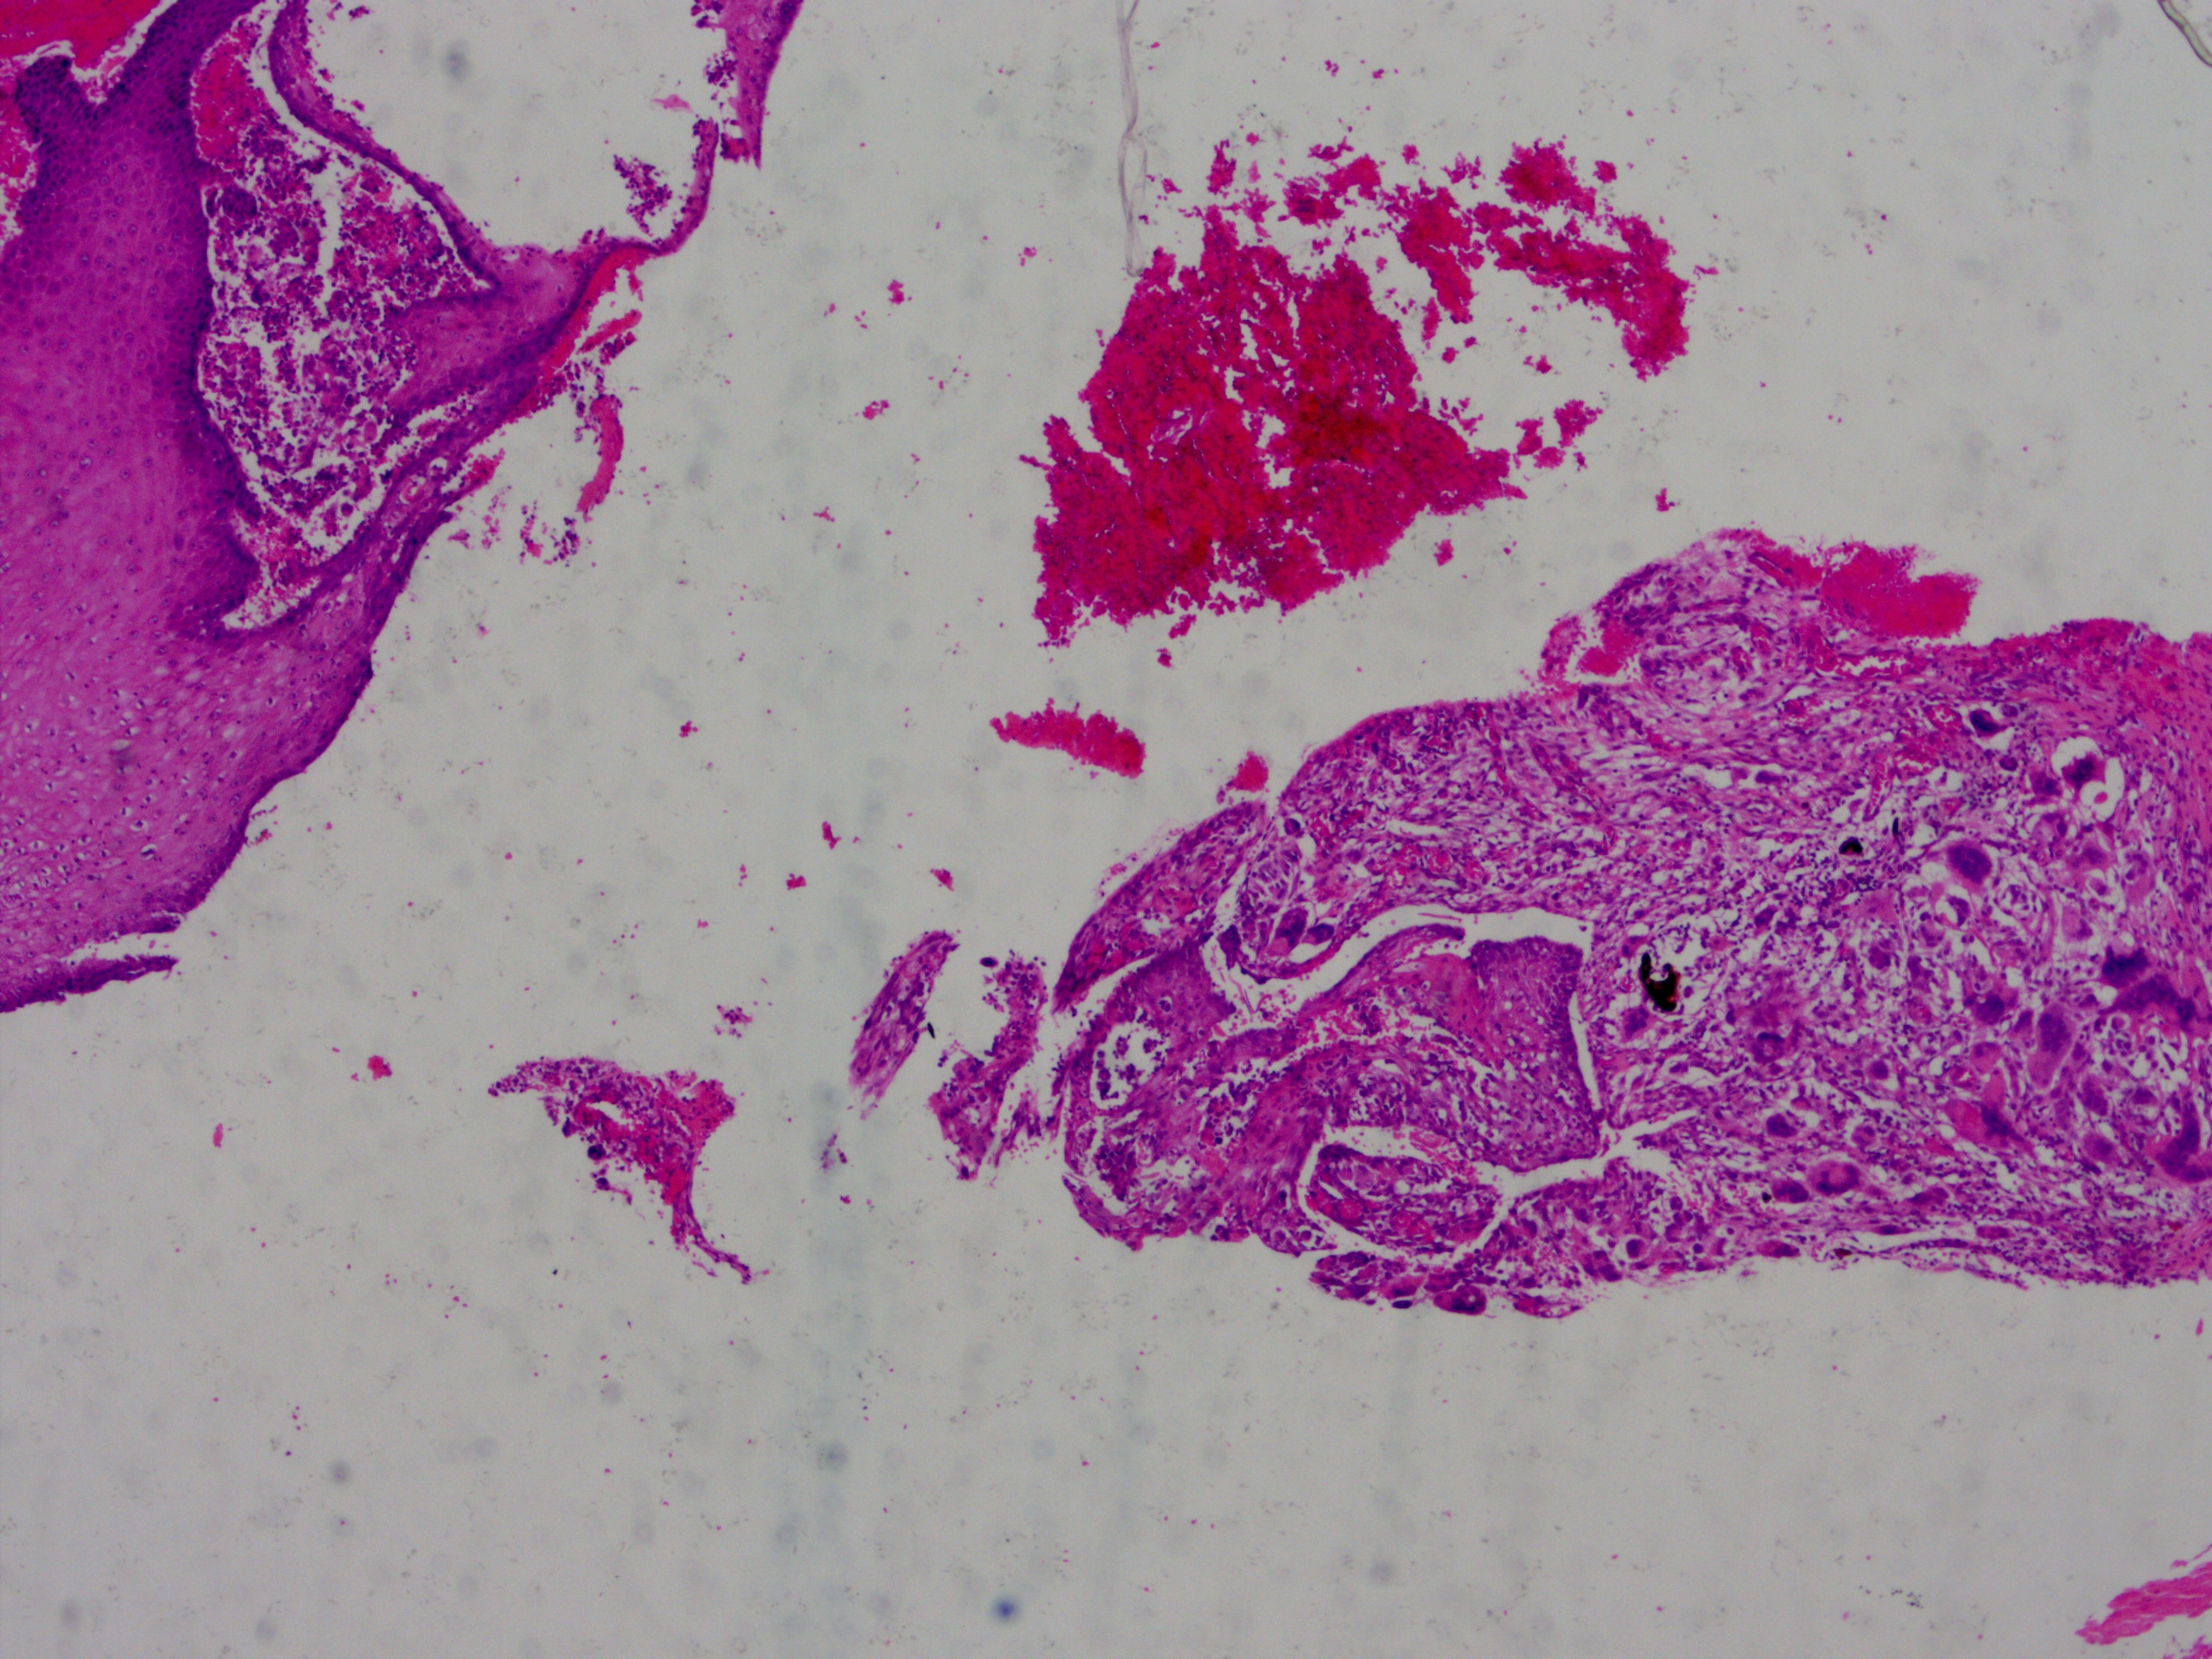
Image 1: H&E stain, ×40.
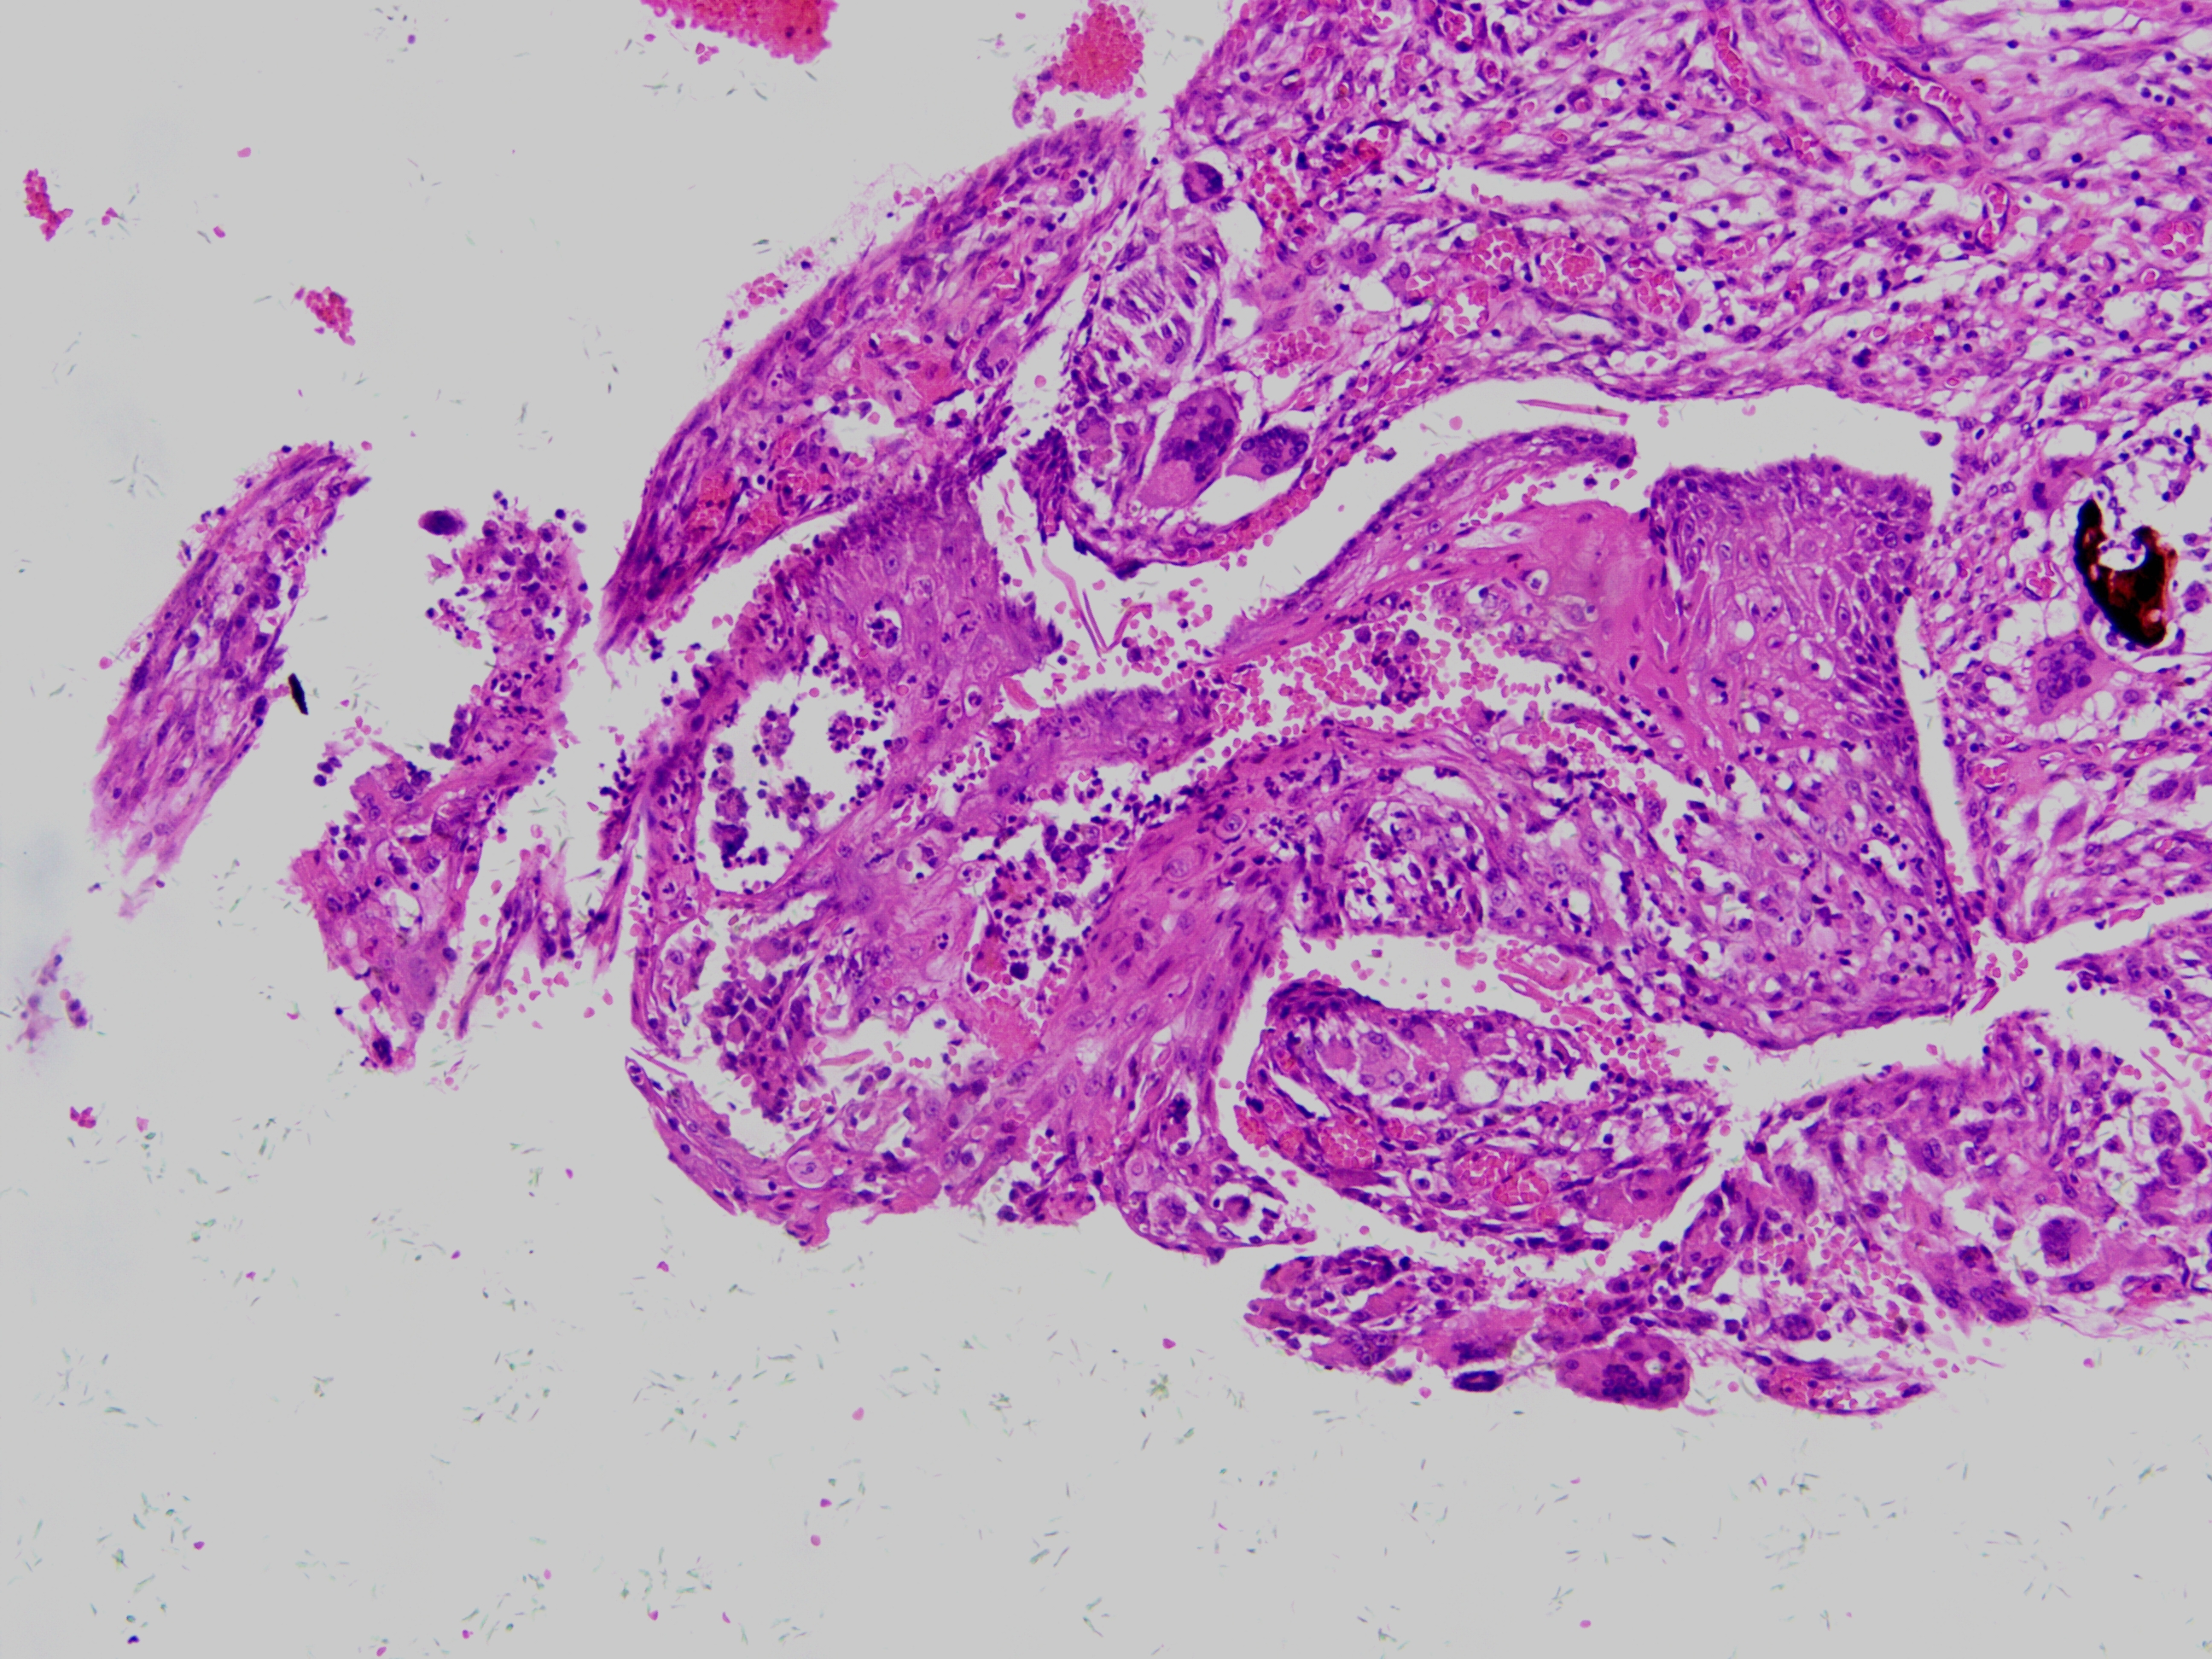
Image 2: H&E stain, ×100.
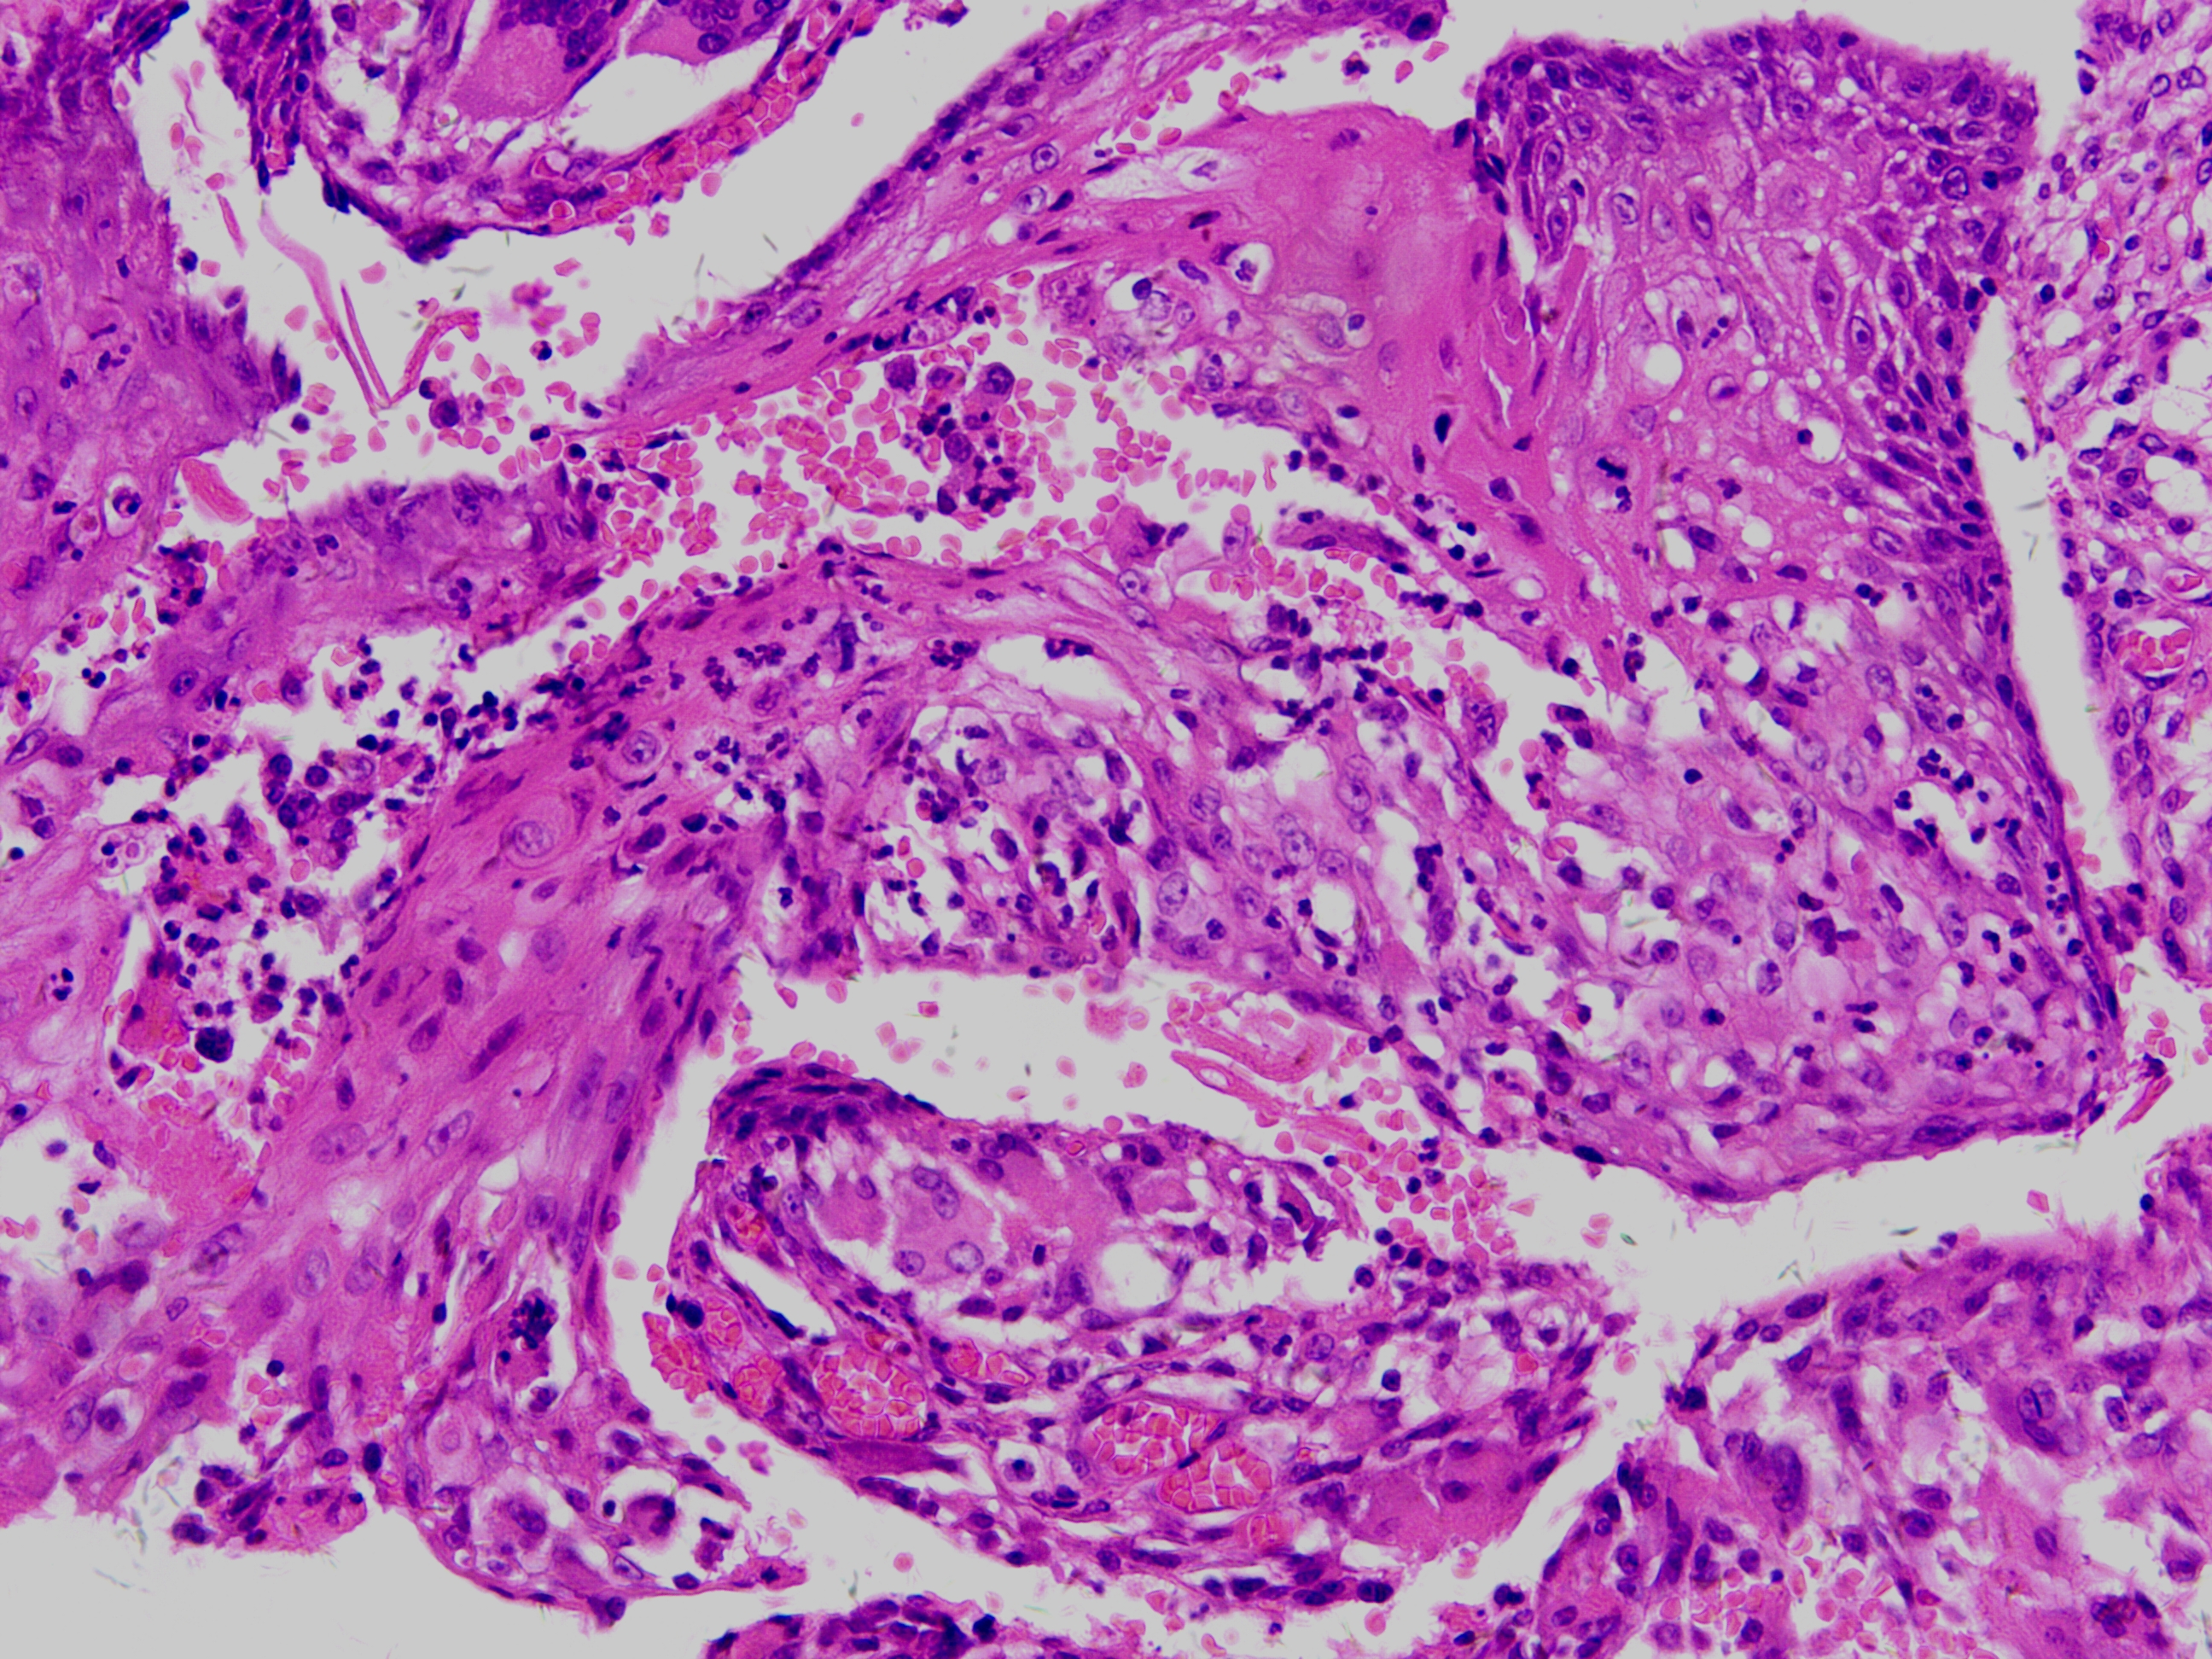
Image 3: H&E stain, ×200.
Light microscopy, hematoxylin and eosin stain, tissue from the gingiva or jaw. In view is the tumor.
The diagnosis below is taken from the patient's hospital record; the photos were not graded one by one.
Diagnosis: squamous cell carcinoma
Tumor differentiation: well differentiated